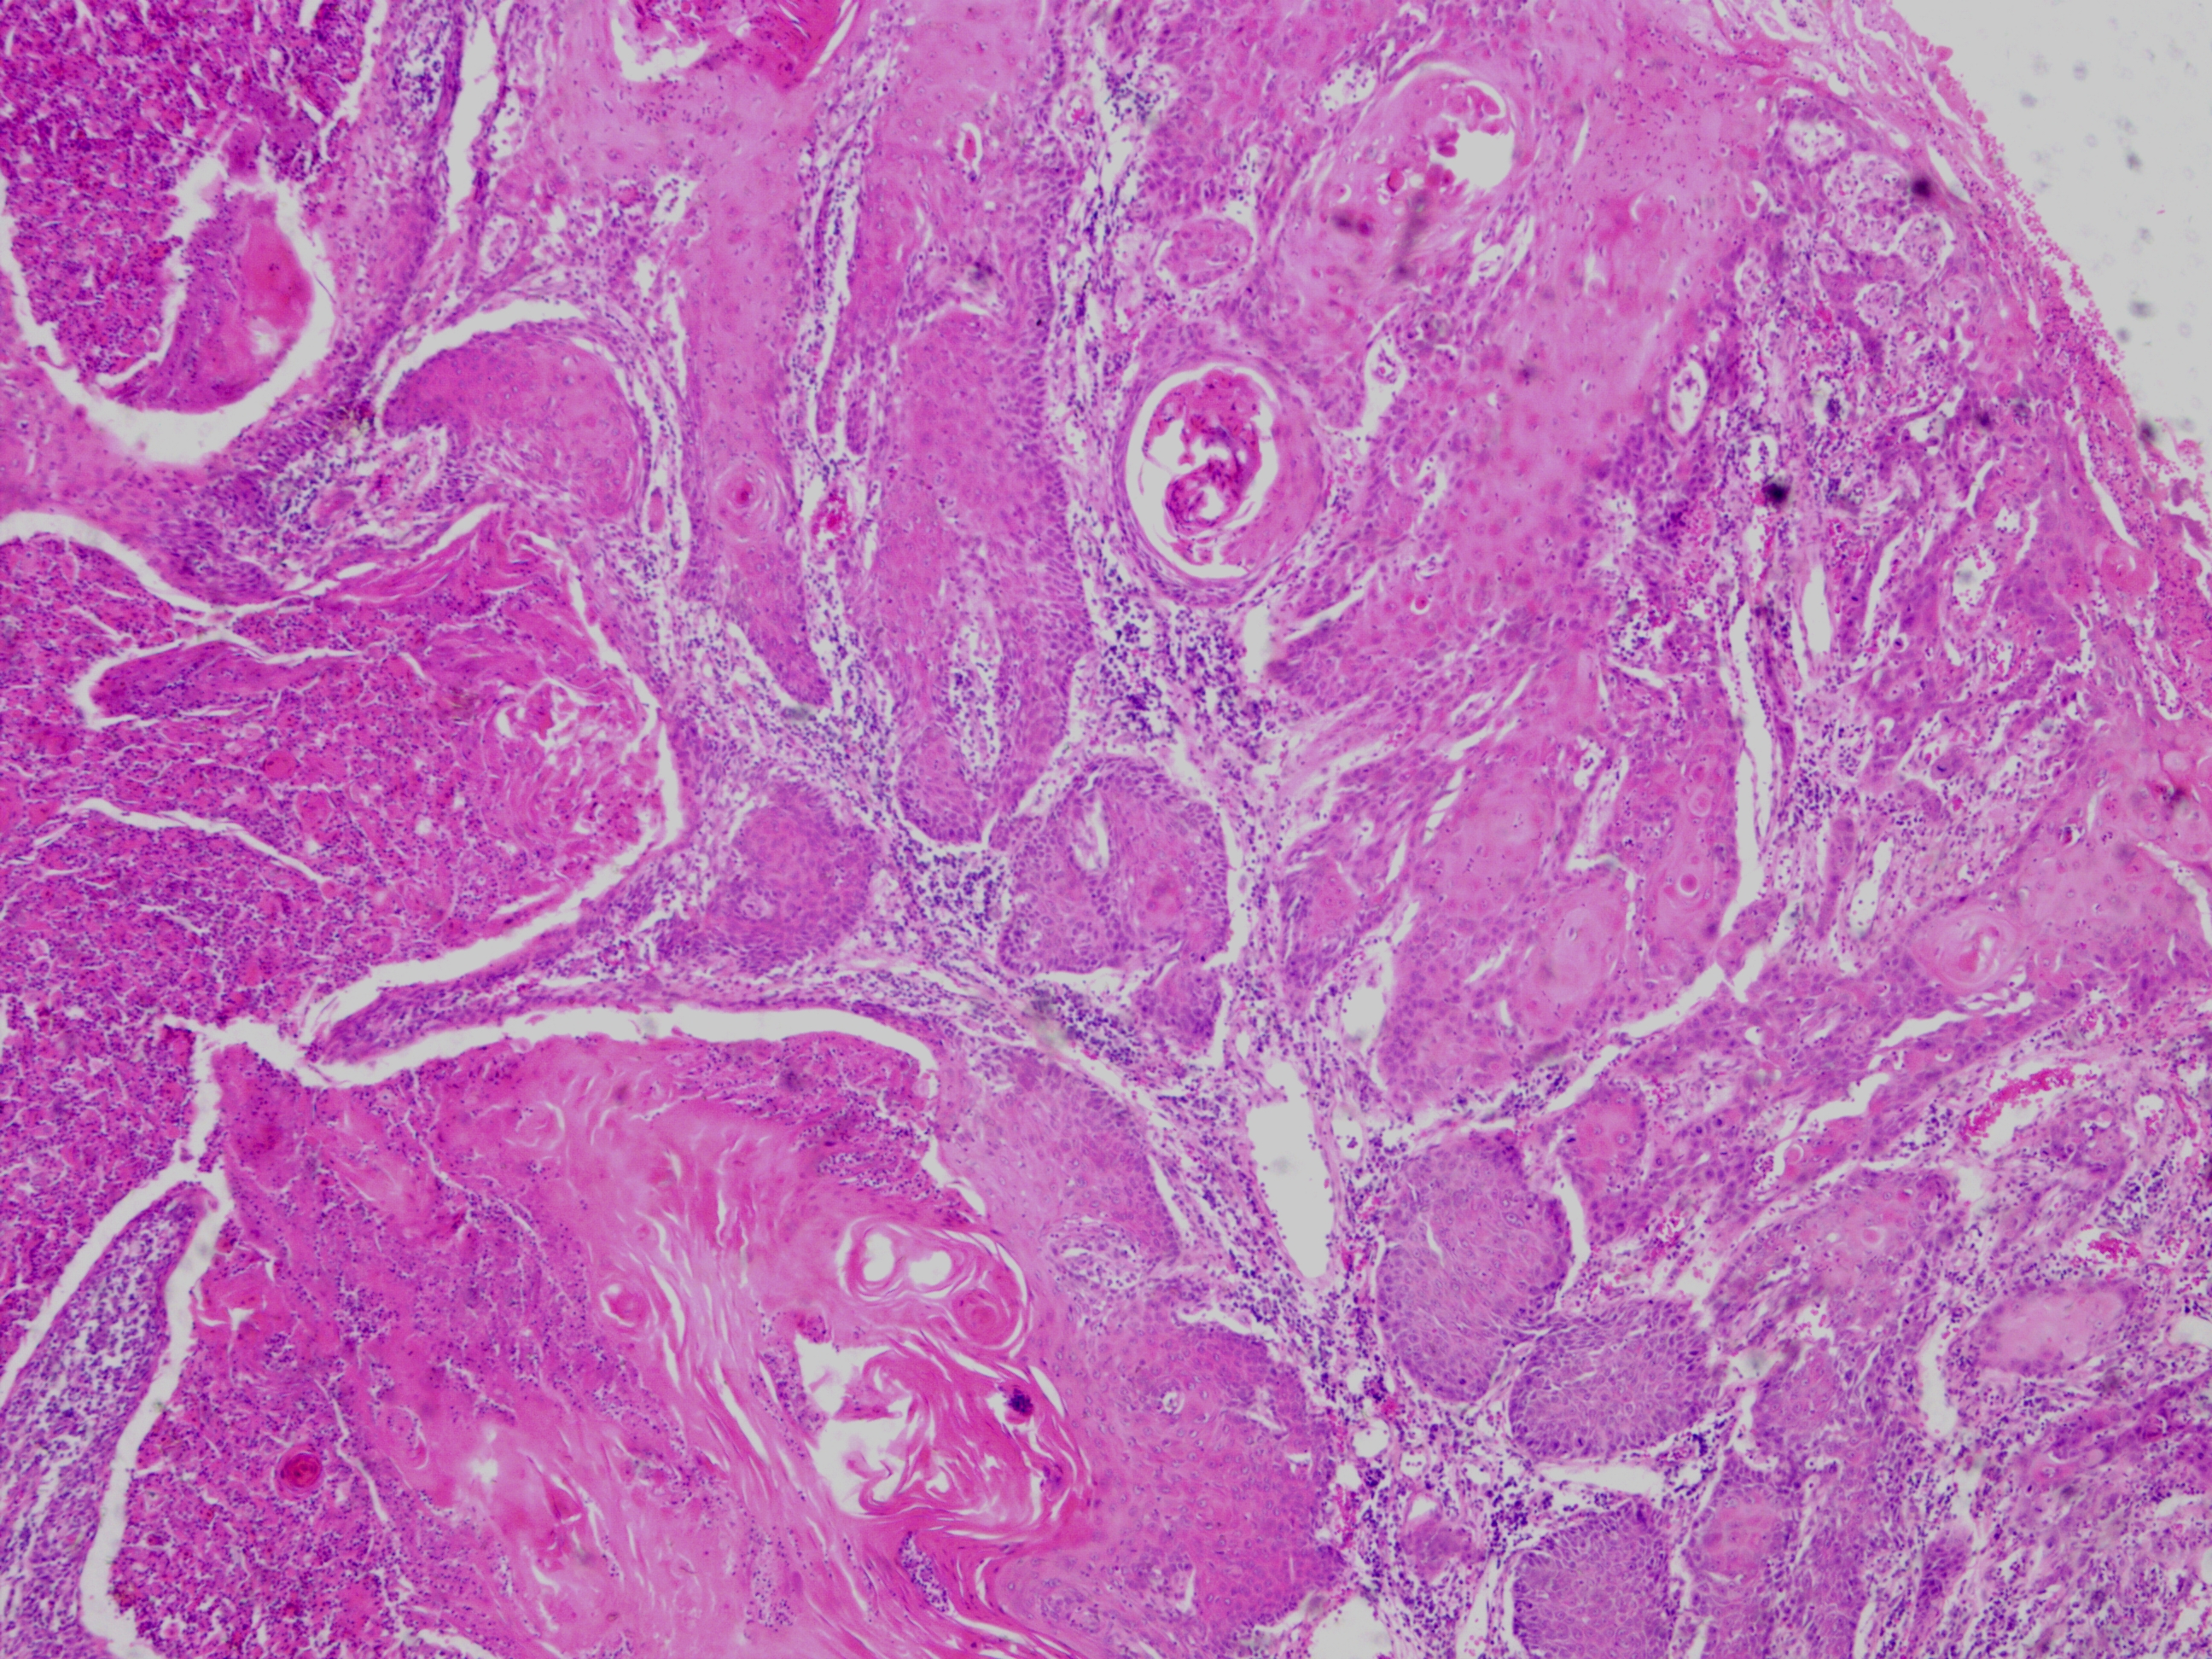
Image 1: H&E stain, total magnification 40×.
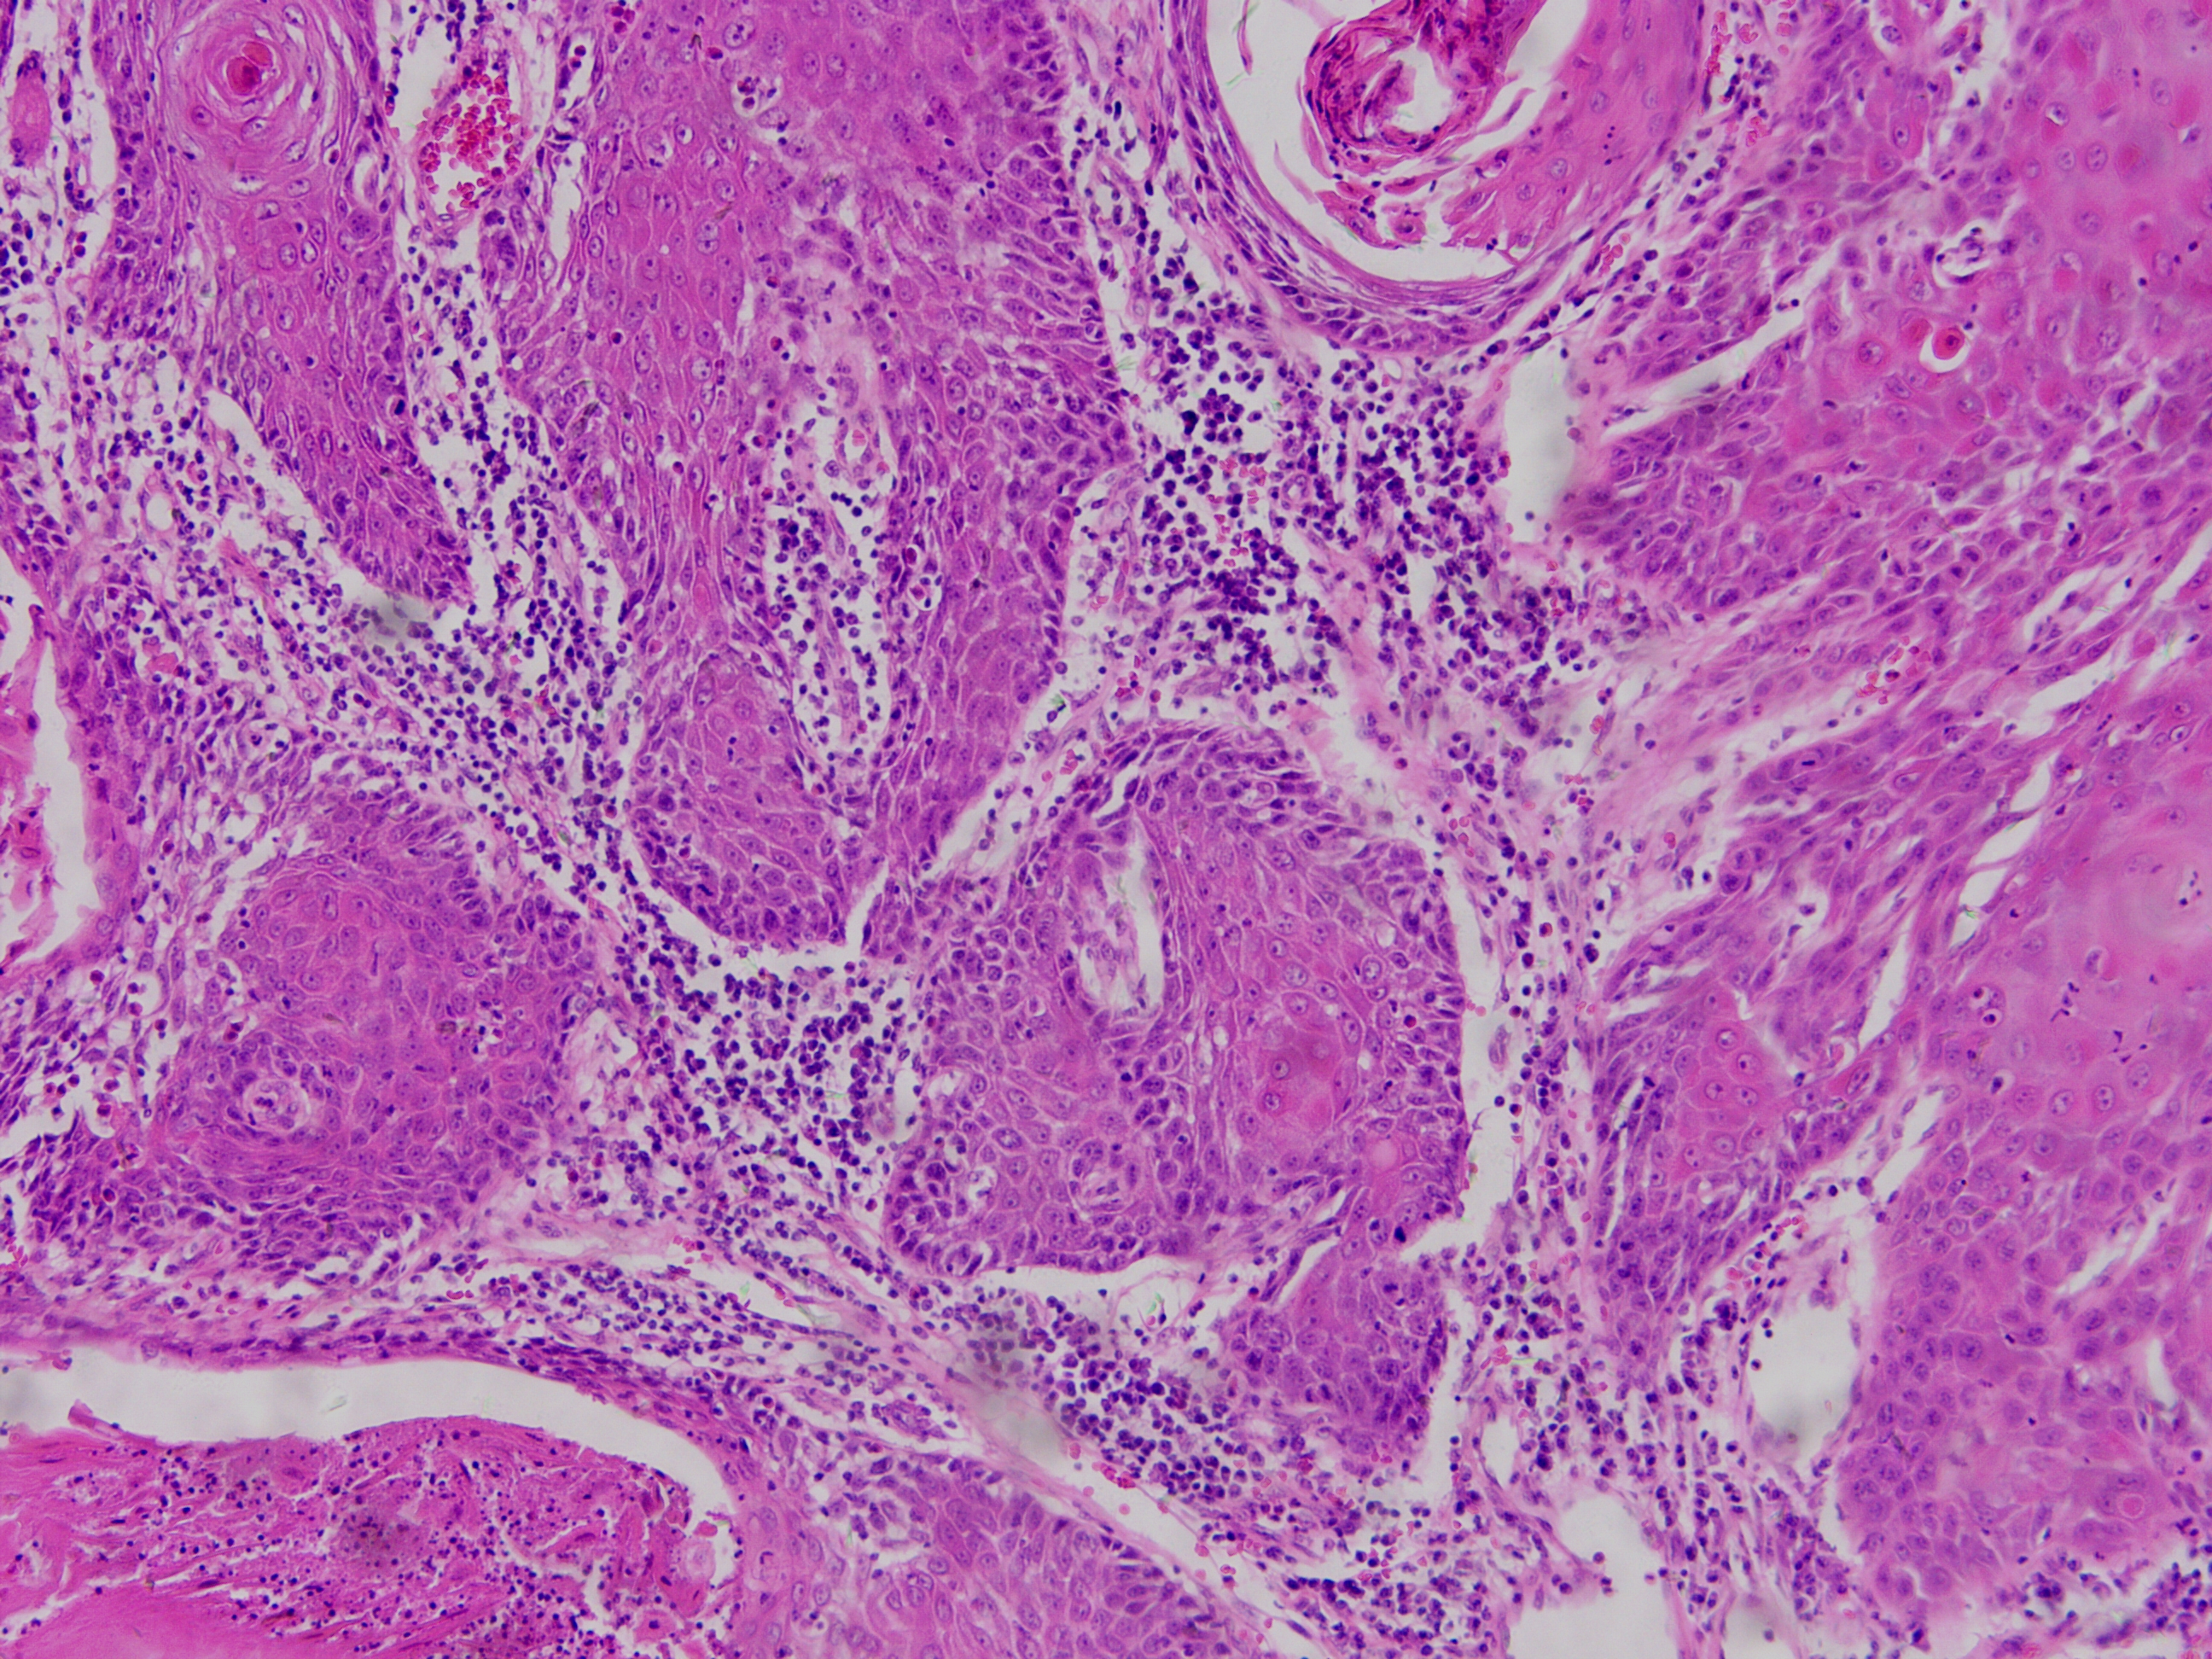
Image 2: H&E stain, total magnification 100×.
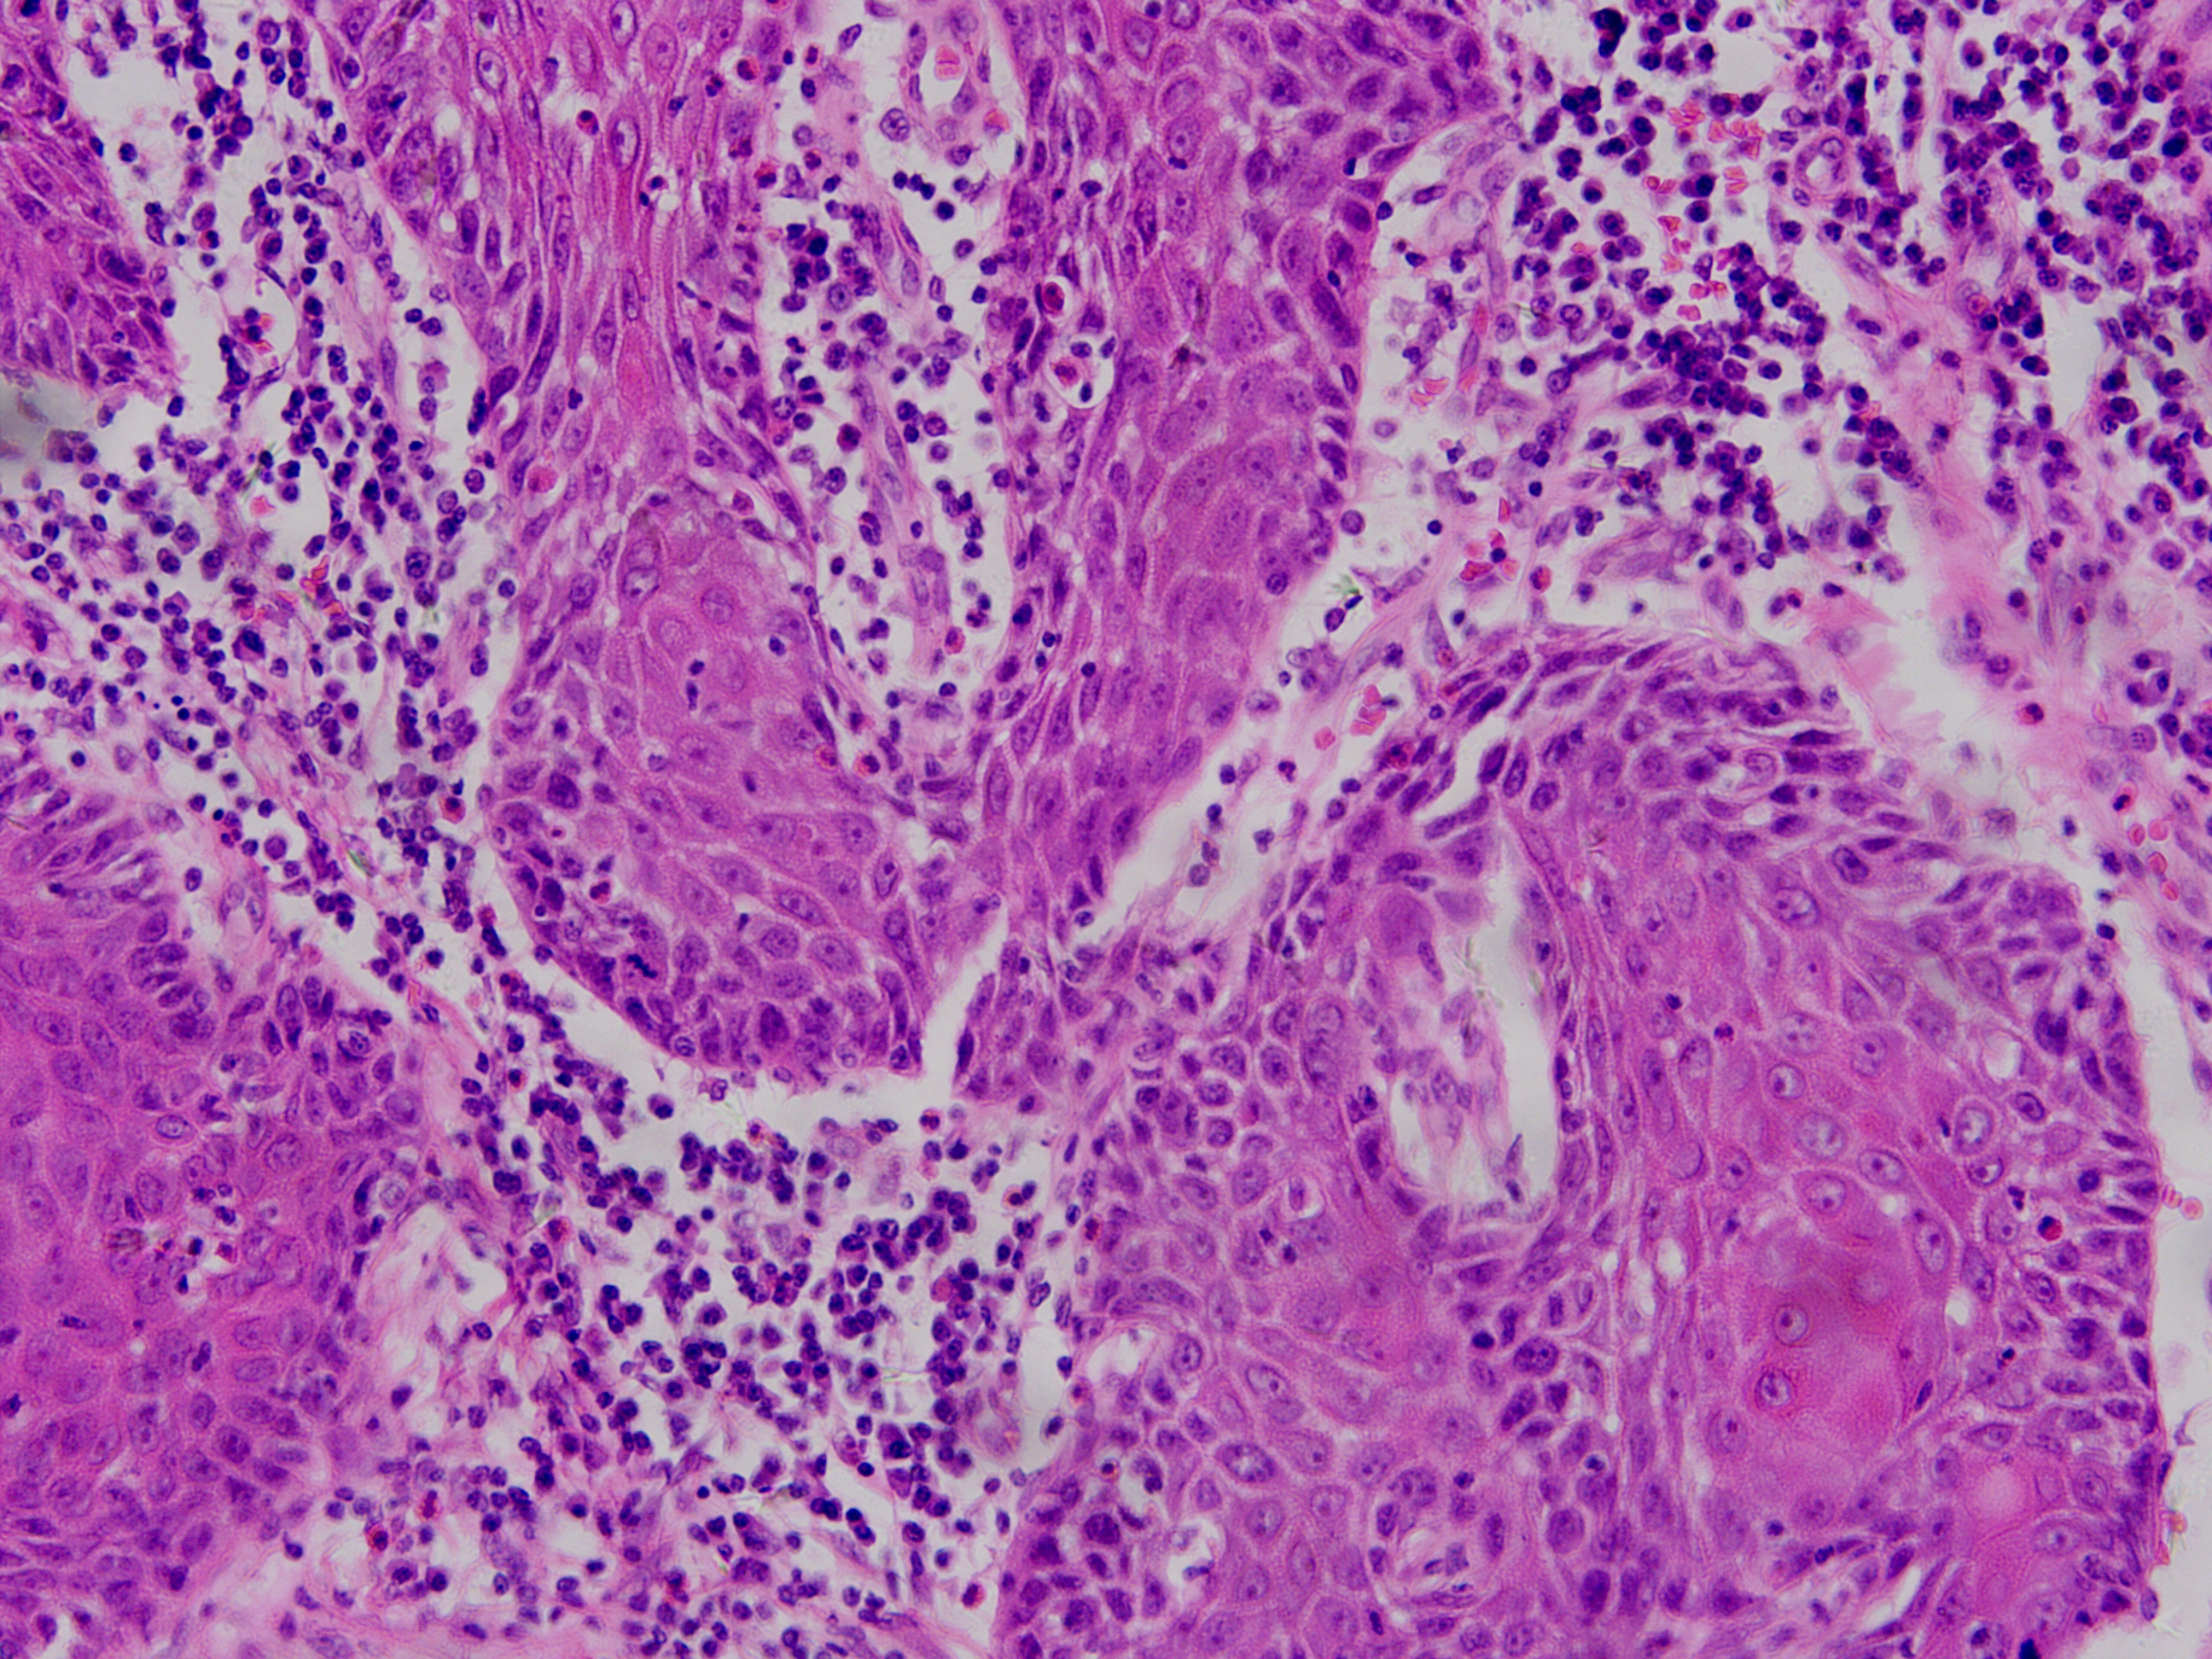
Image 3: H&E stain, total magnification 200×.
Three microscope photos: a lesion removed from the gingiva or jaw, stained with H&E, showing the central part of the tumor.
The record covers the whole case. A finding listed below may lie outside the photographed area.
The diagnosis is oral squamous cell carcinoma, well differentiated. The record notes metastasis to head and neck lymph nodes. No evidence of perineural invasion or intravascular tumor emboli is recorded. The surgical margin was negative.